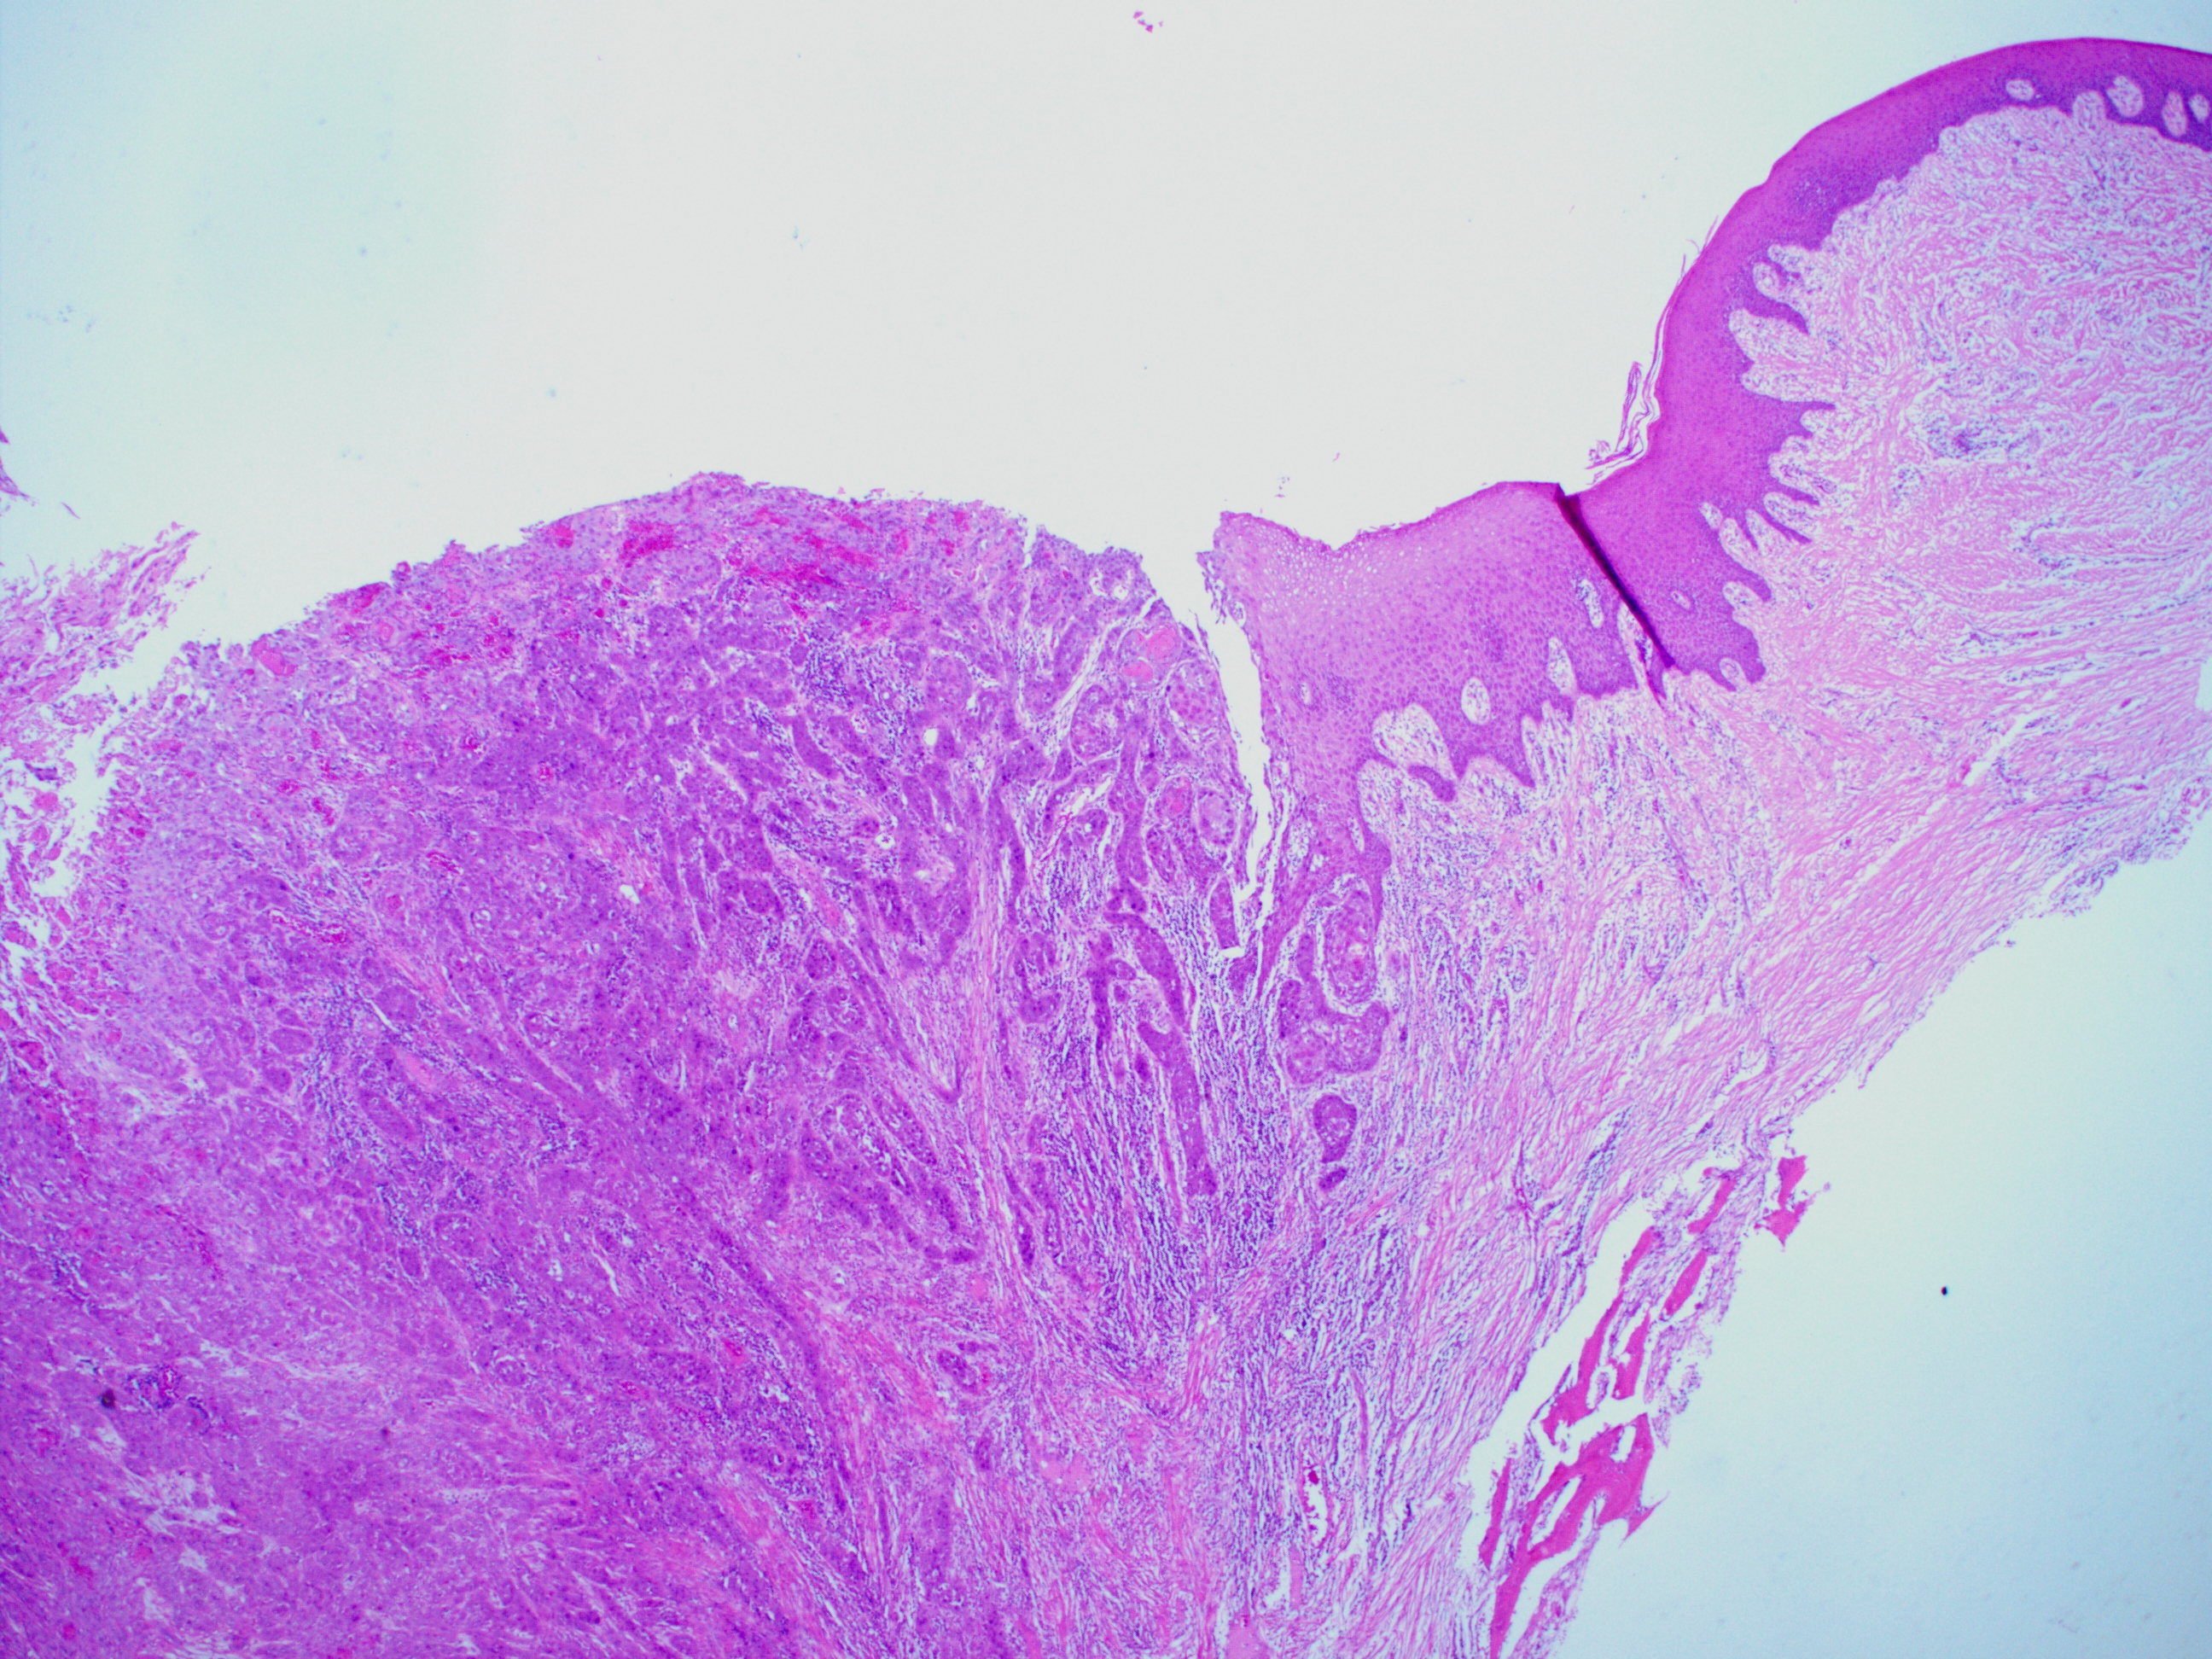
Figure 1. H&E, original magnification ×20.
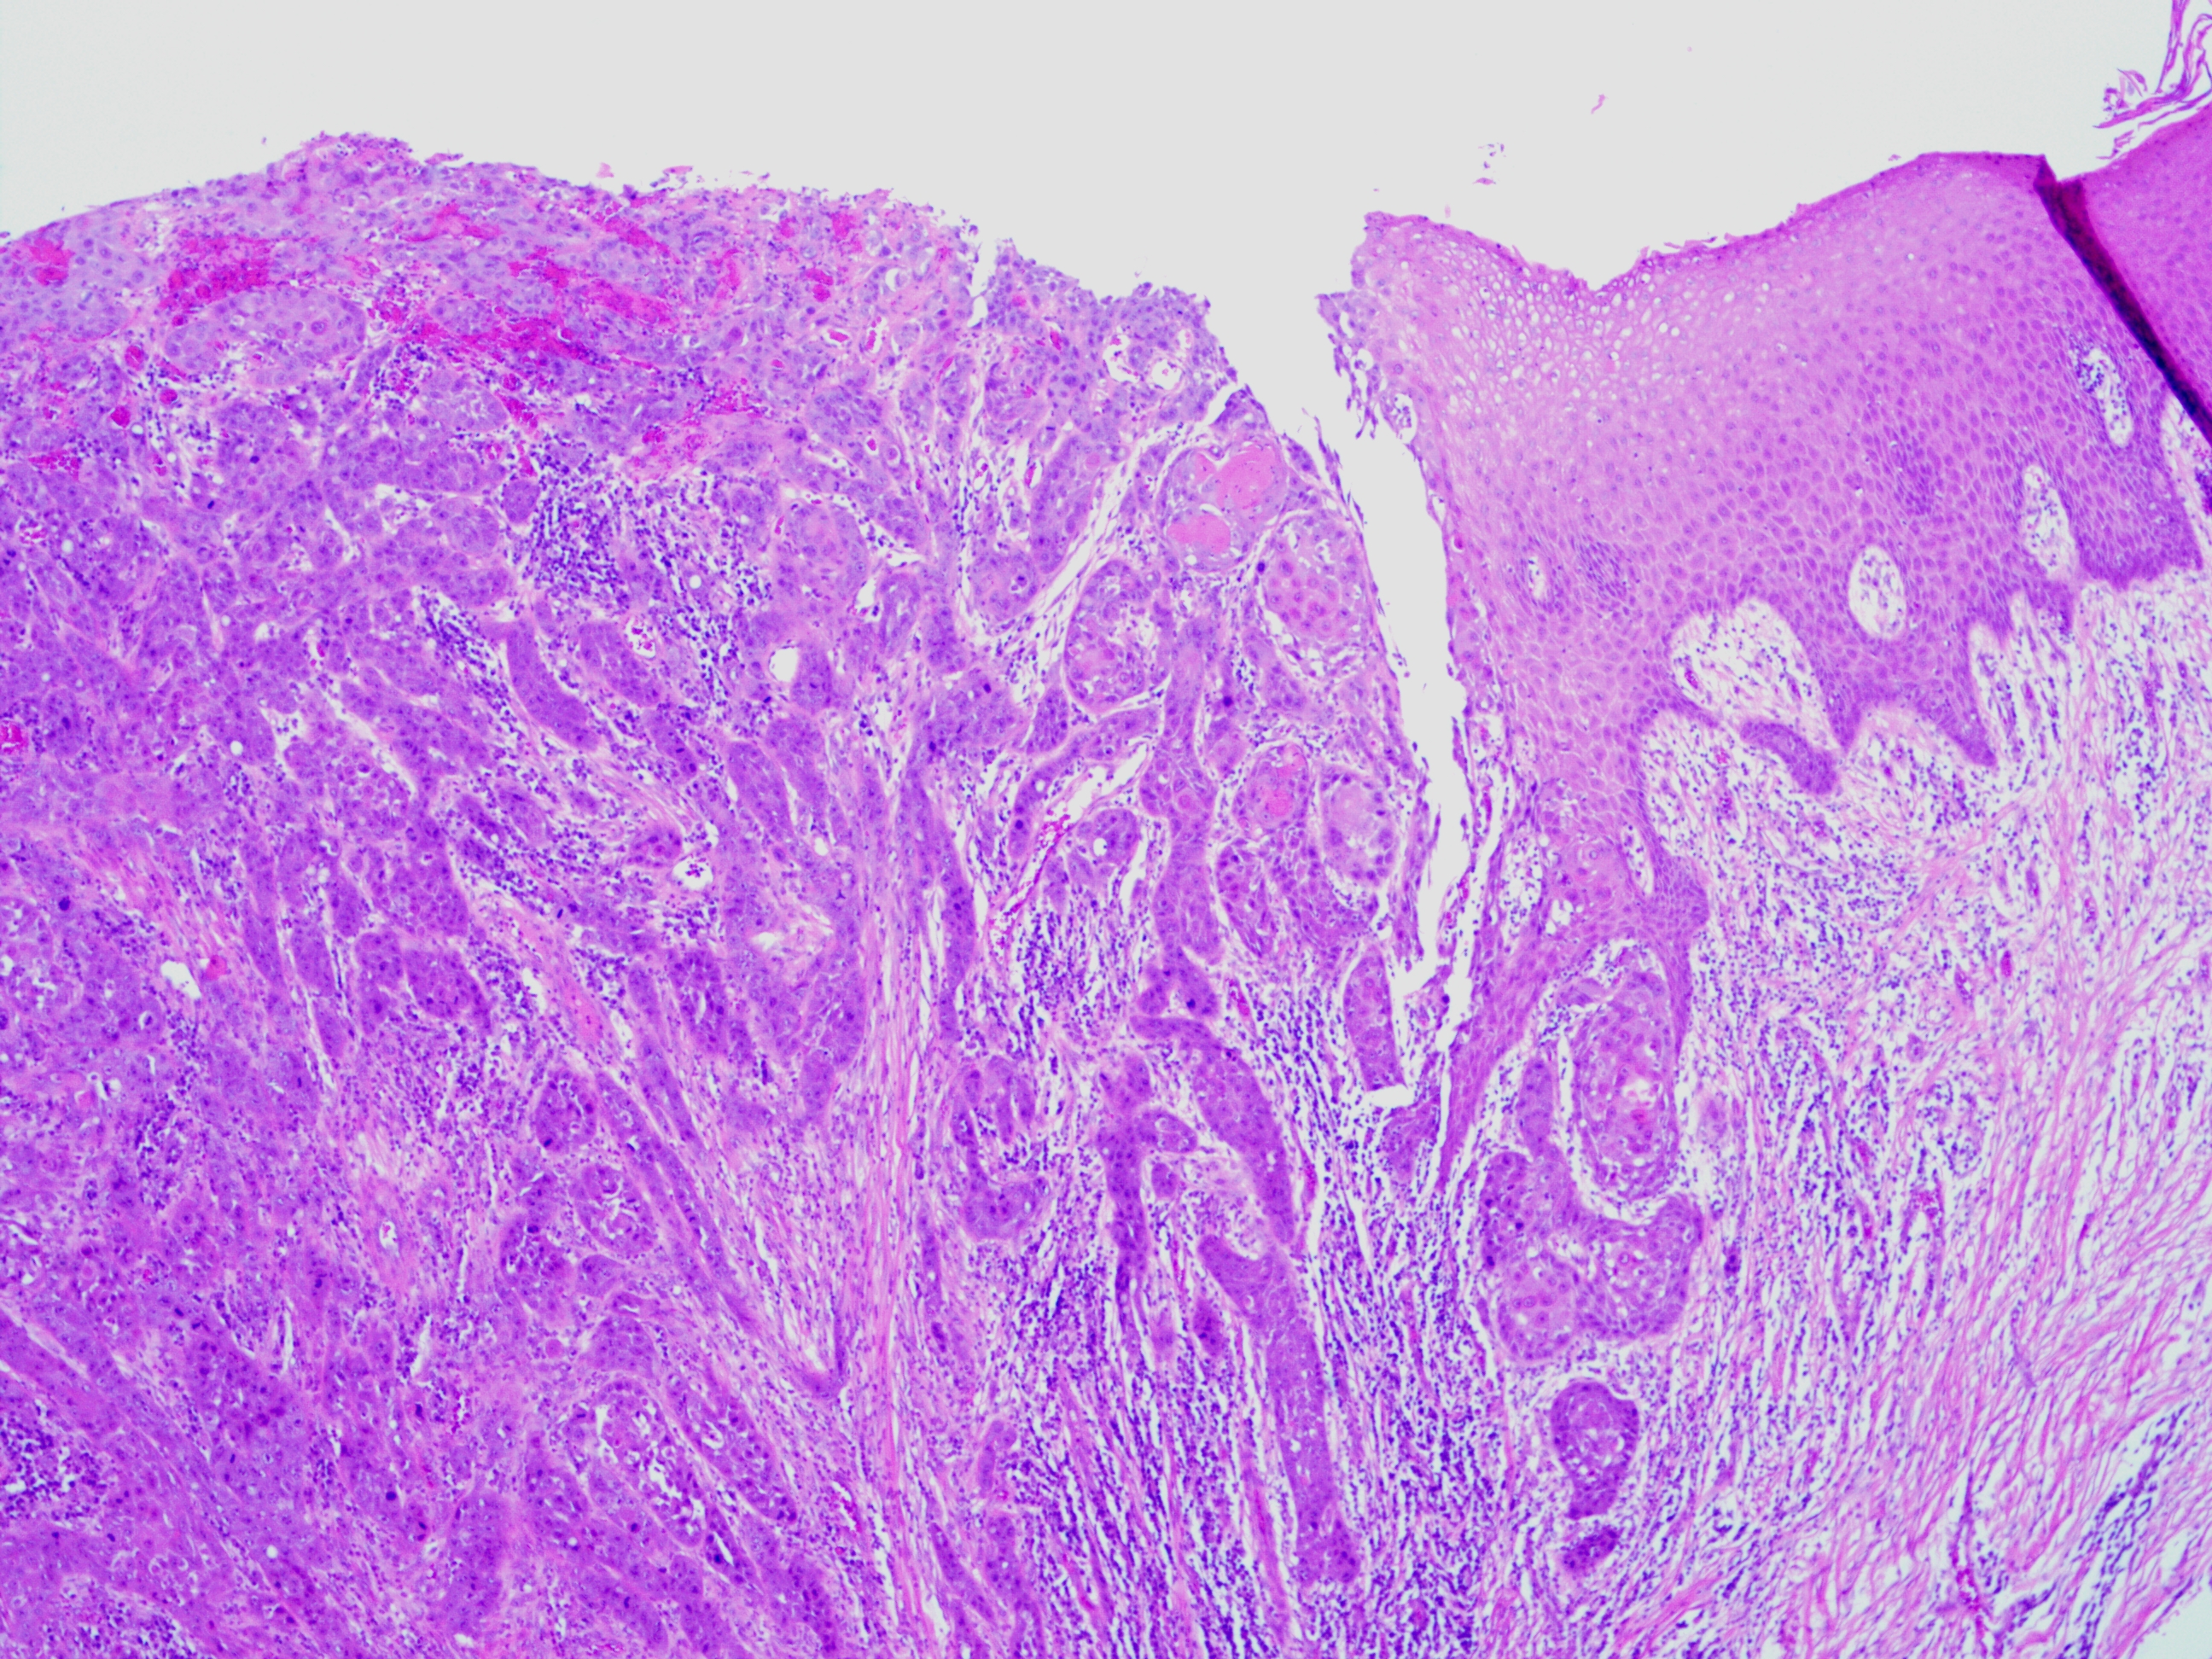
Figure 2. H&E, original magnification ×40.
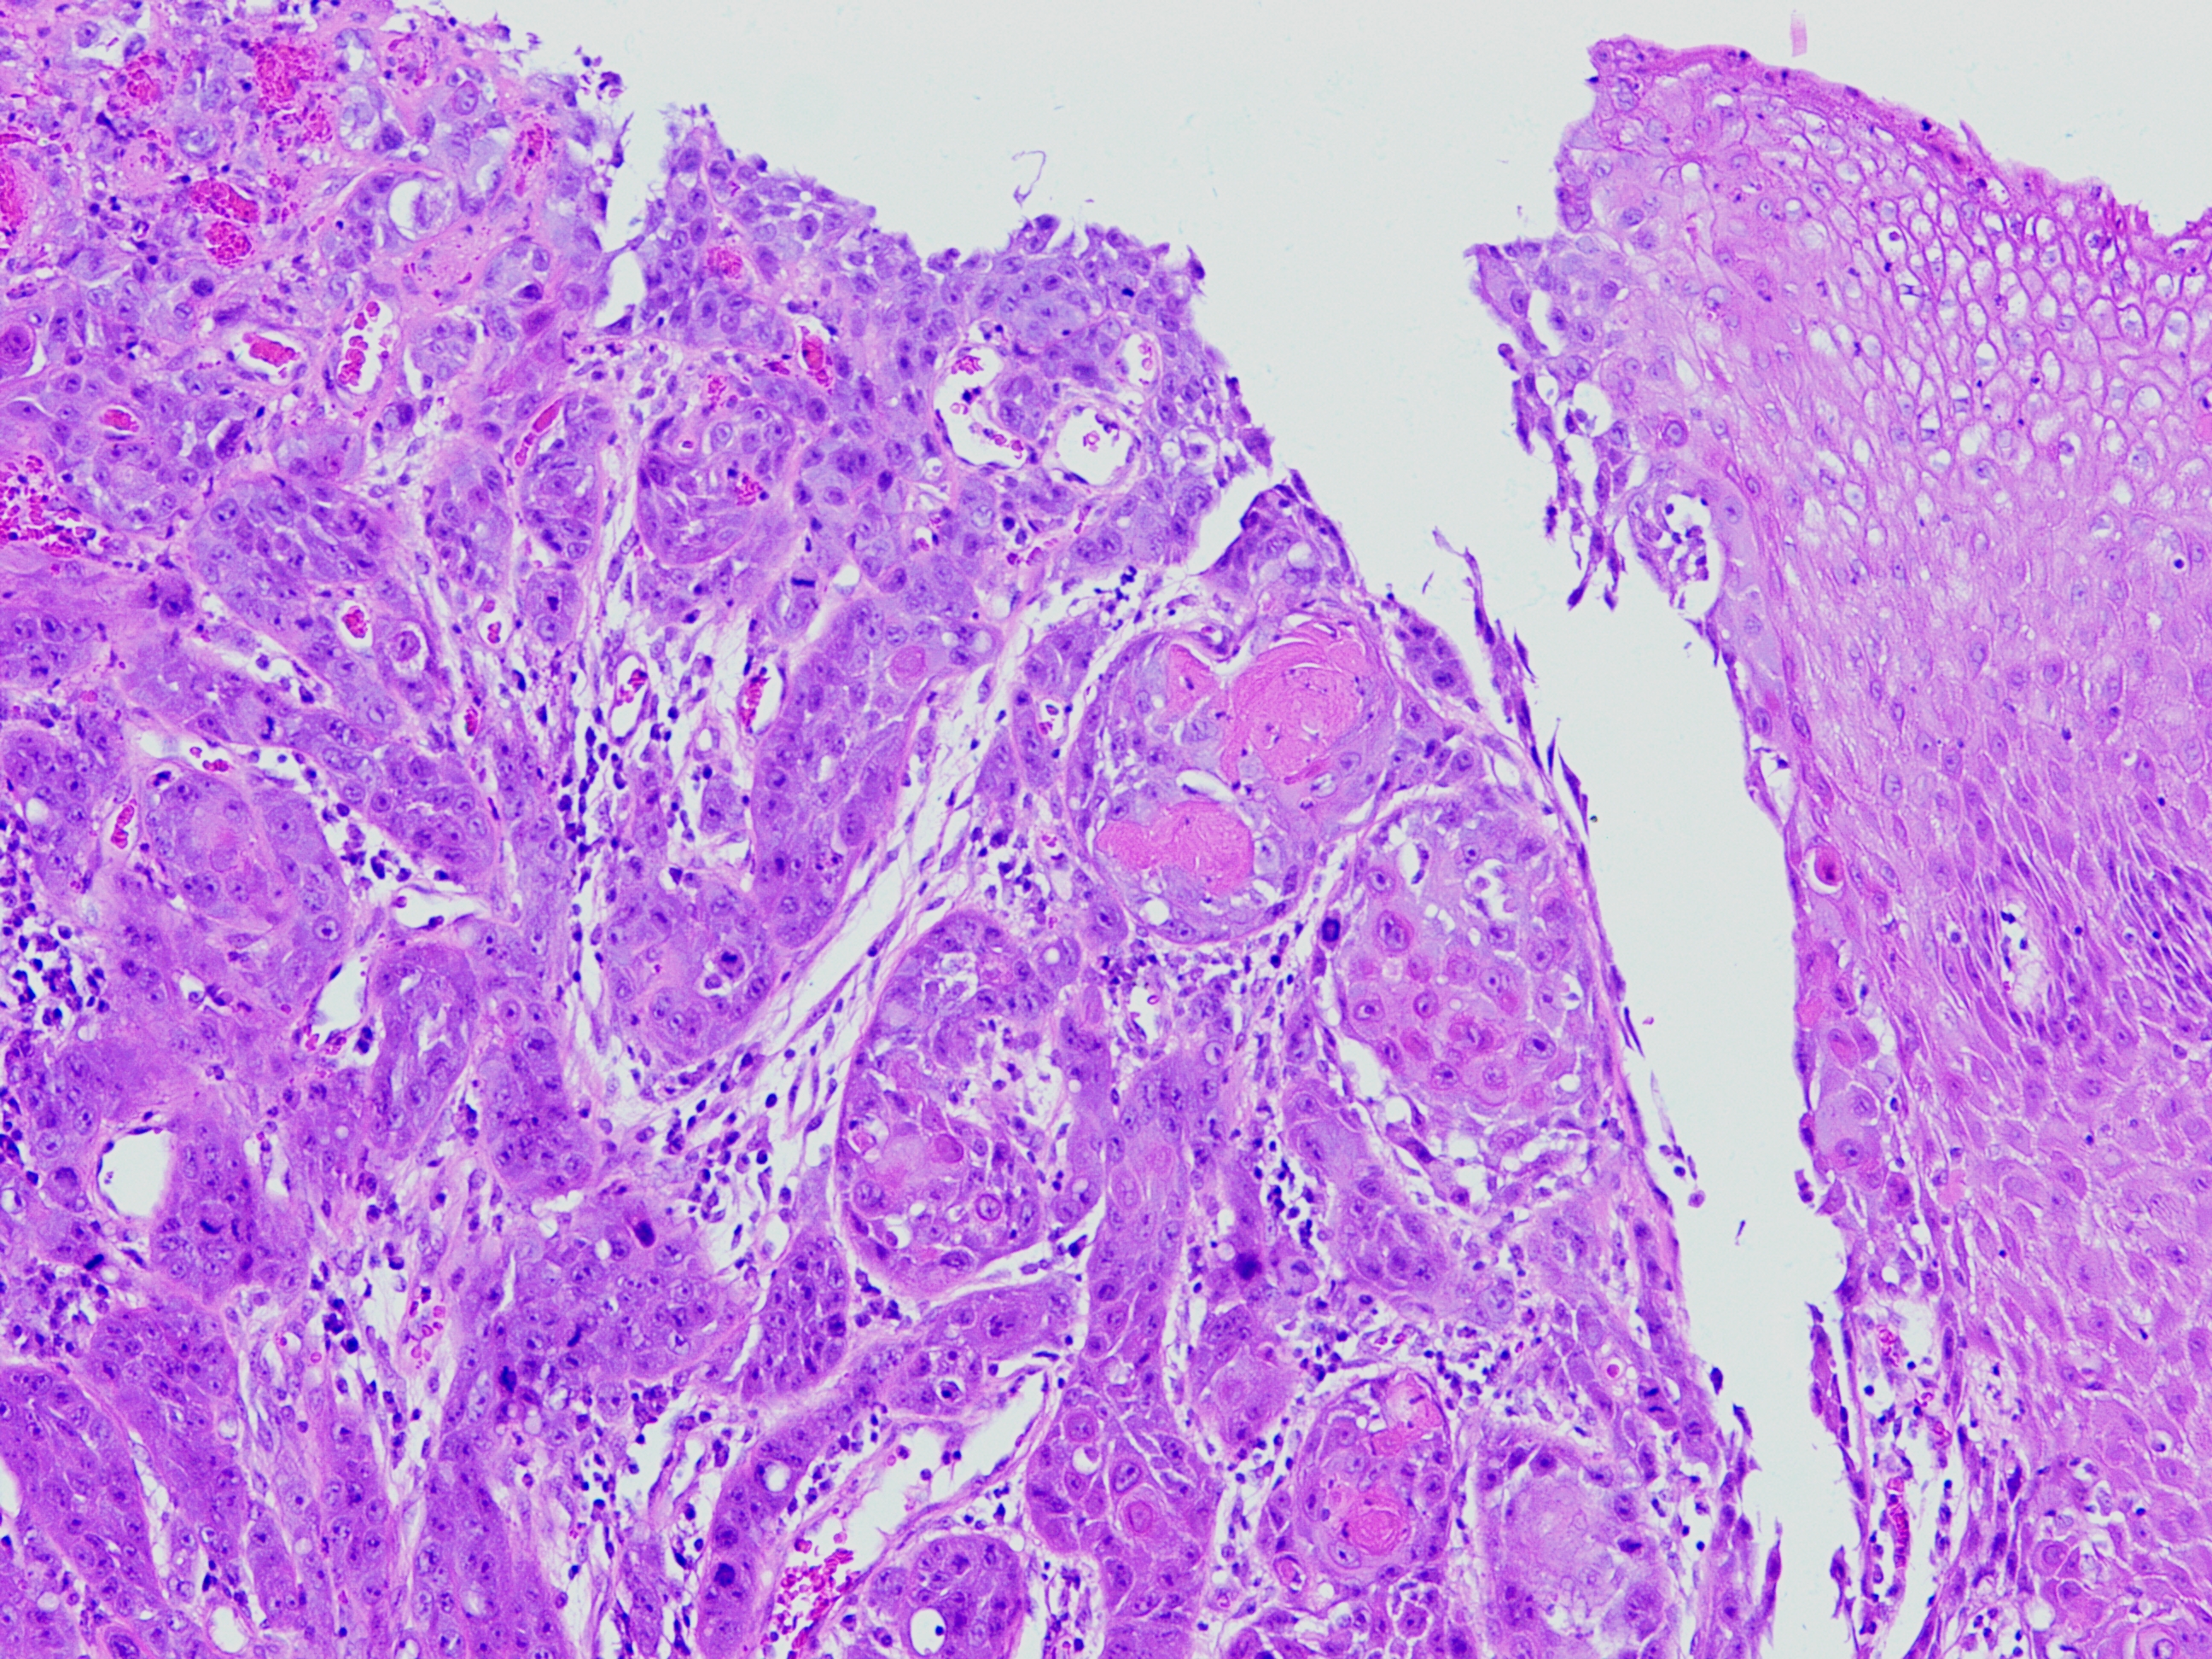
Figure 3. H&E, original magnification ×100.
Three microscope photos: a lesion removed from the inner cheek, stained with H&E, showing the lesion.
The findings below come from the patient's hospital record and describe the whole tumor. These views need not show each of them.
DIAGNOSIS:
Squamous cell carcinoma (SCC), poorly differentiated.
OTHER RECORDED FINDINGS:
The record shows no perineural invasion or vascular invasion. The record gives the resection margin as negative.